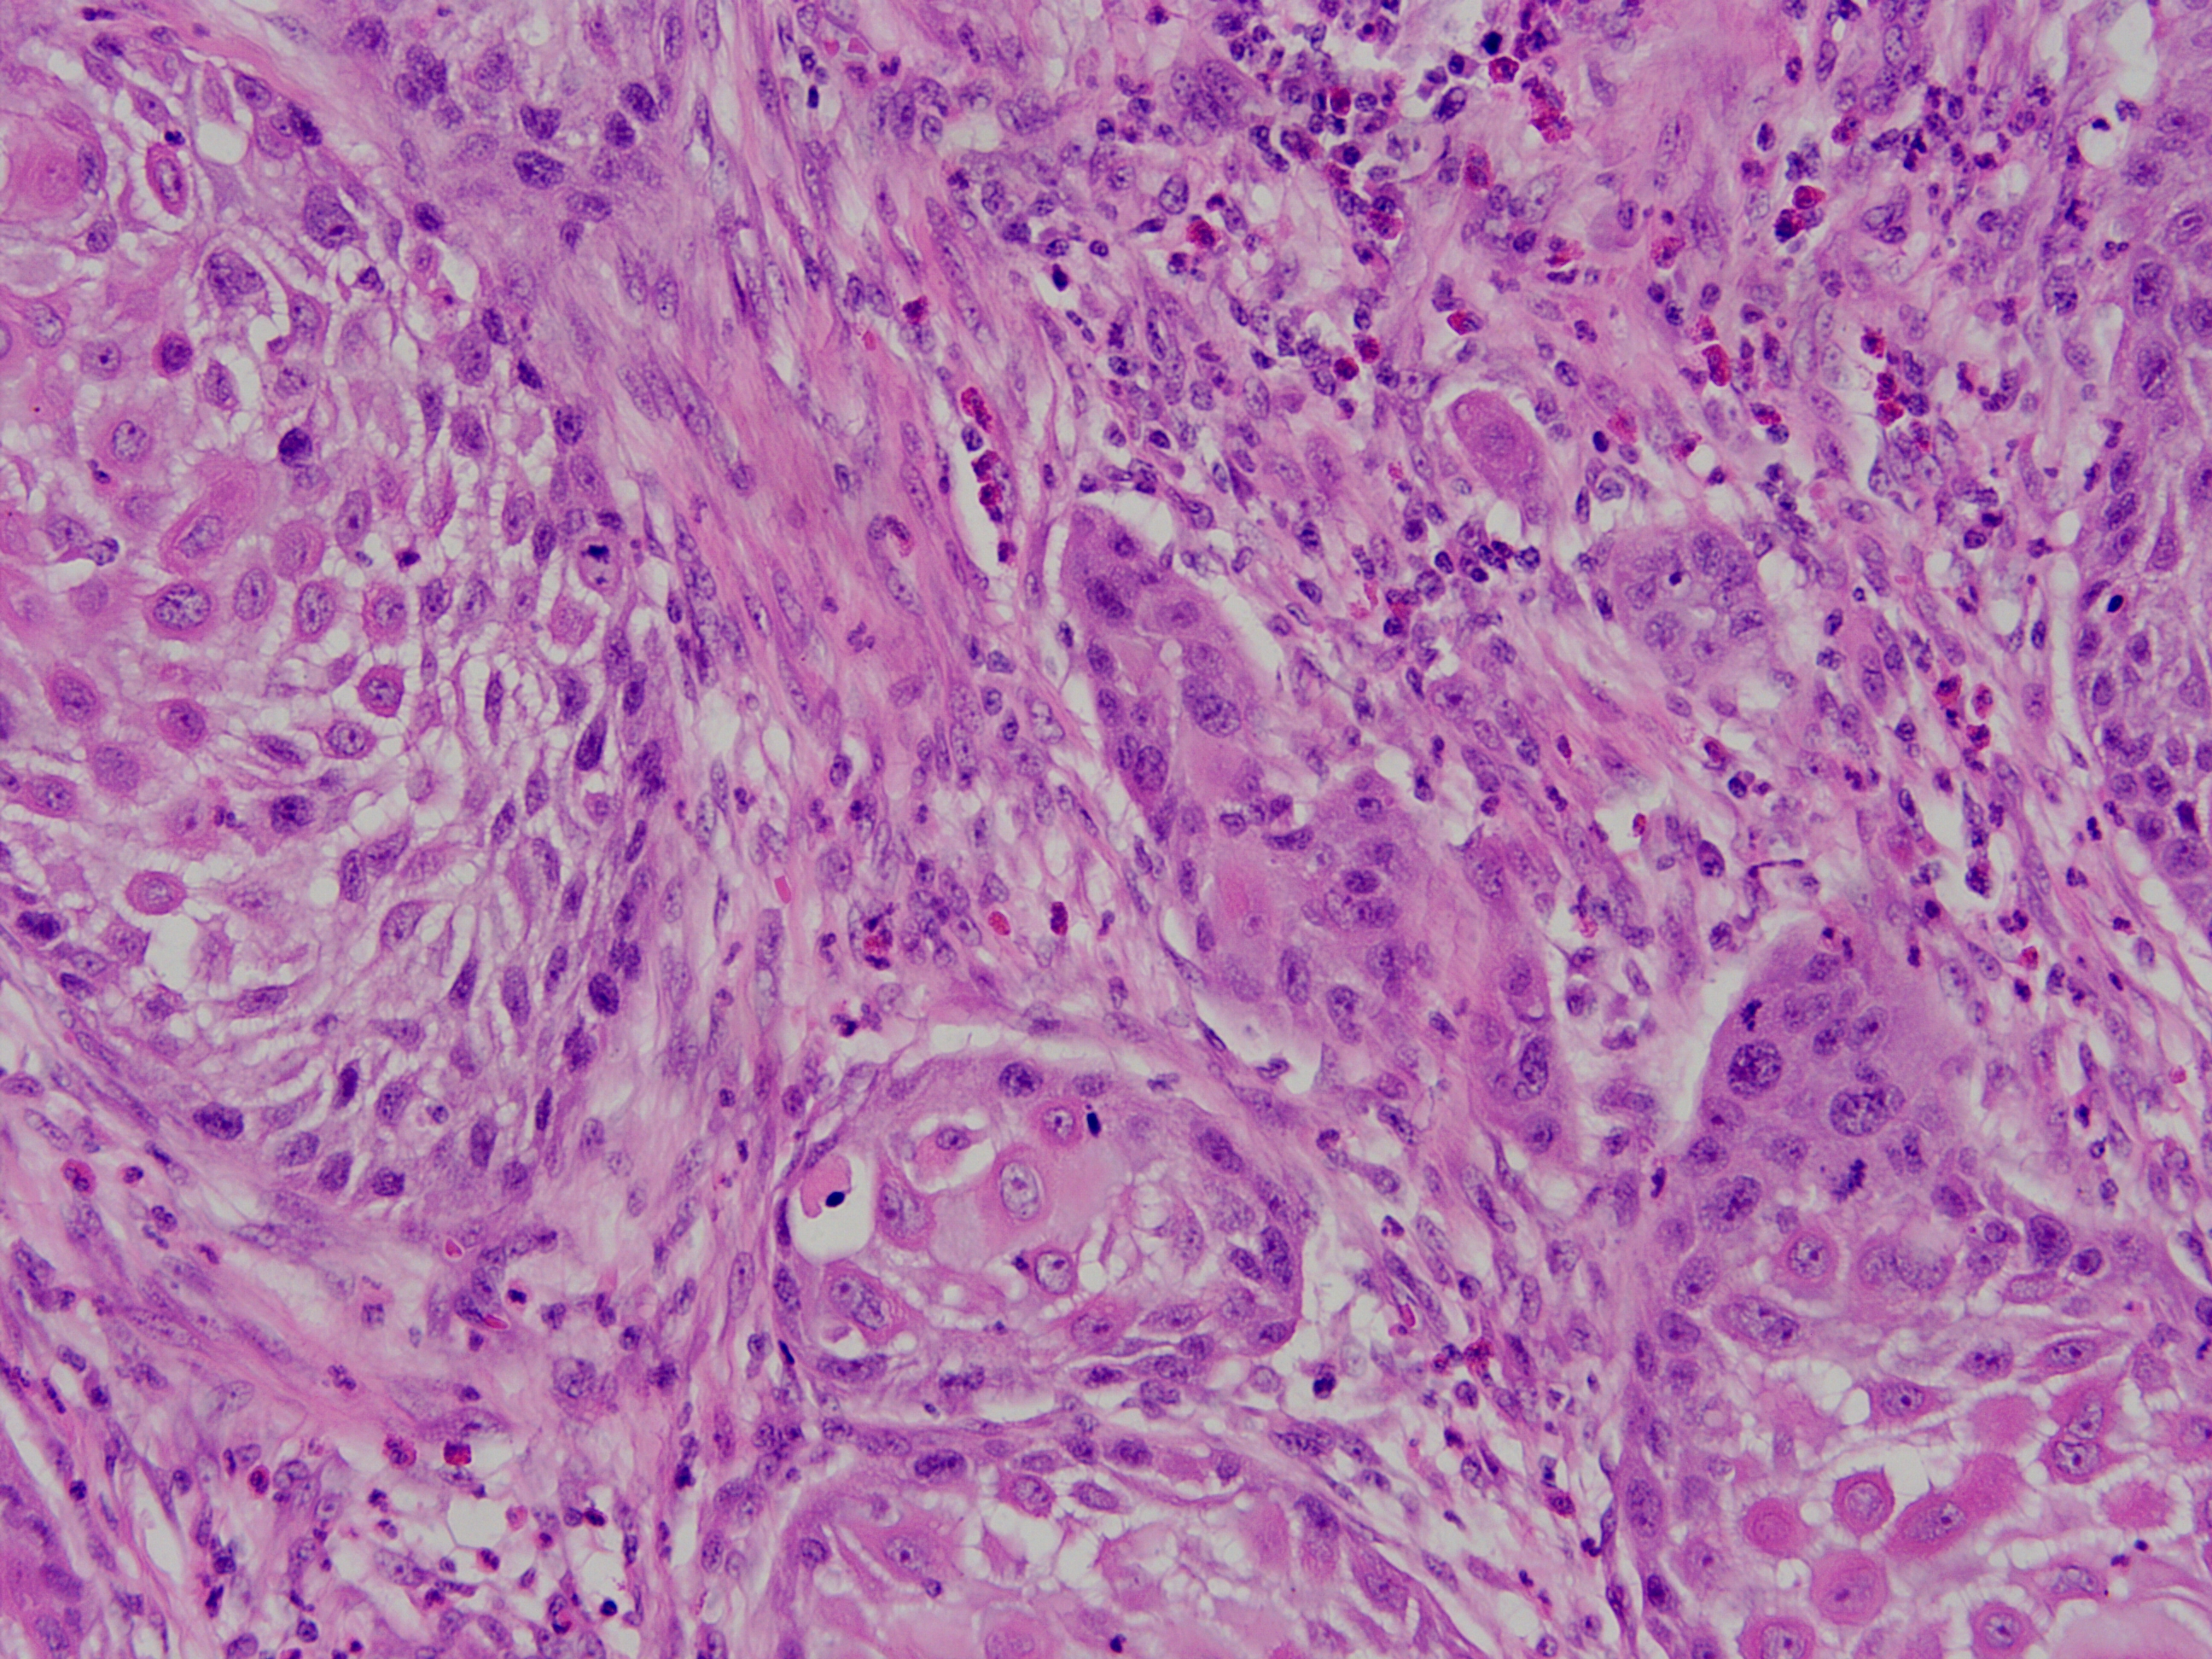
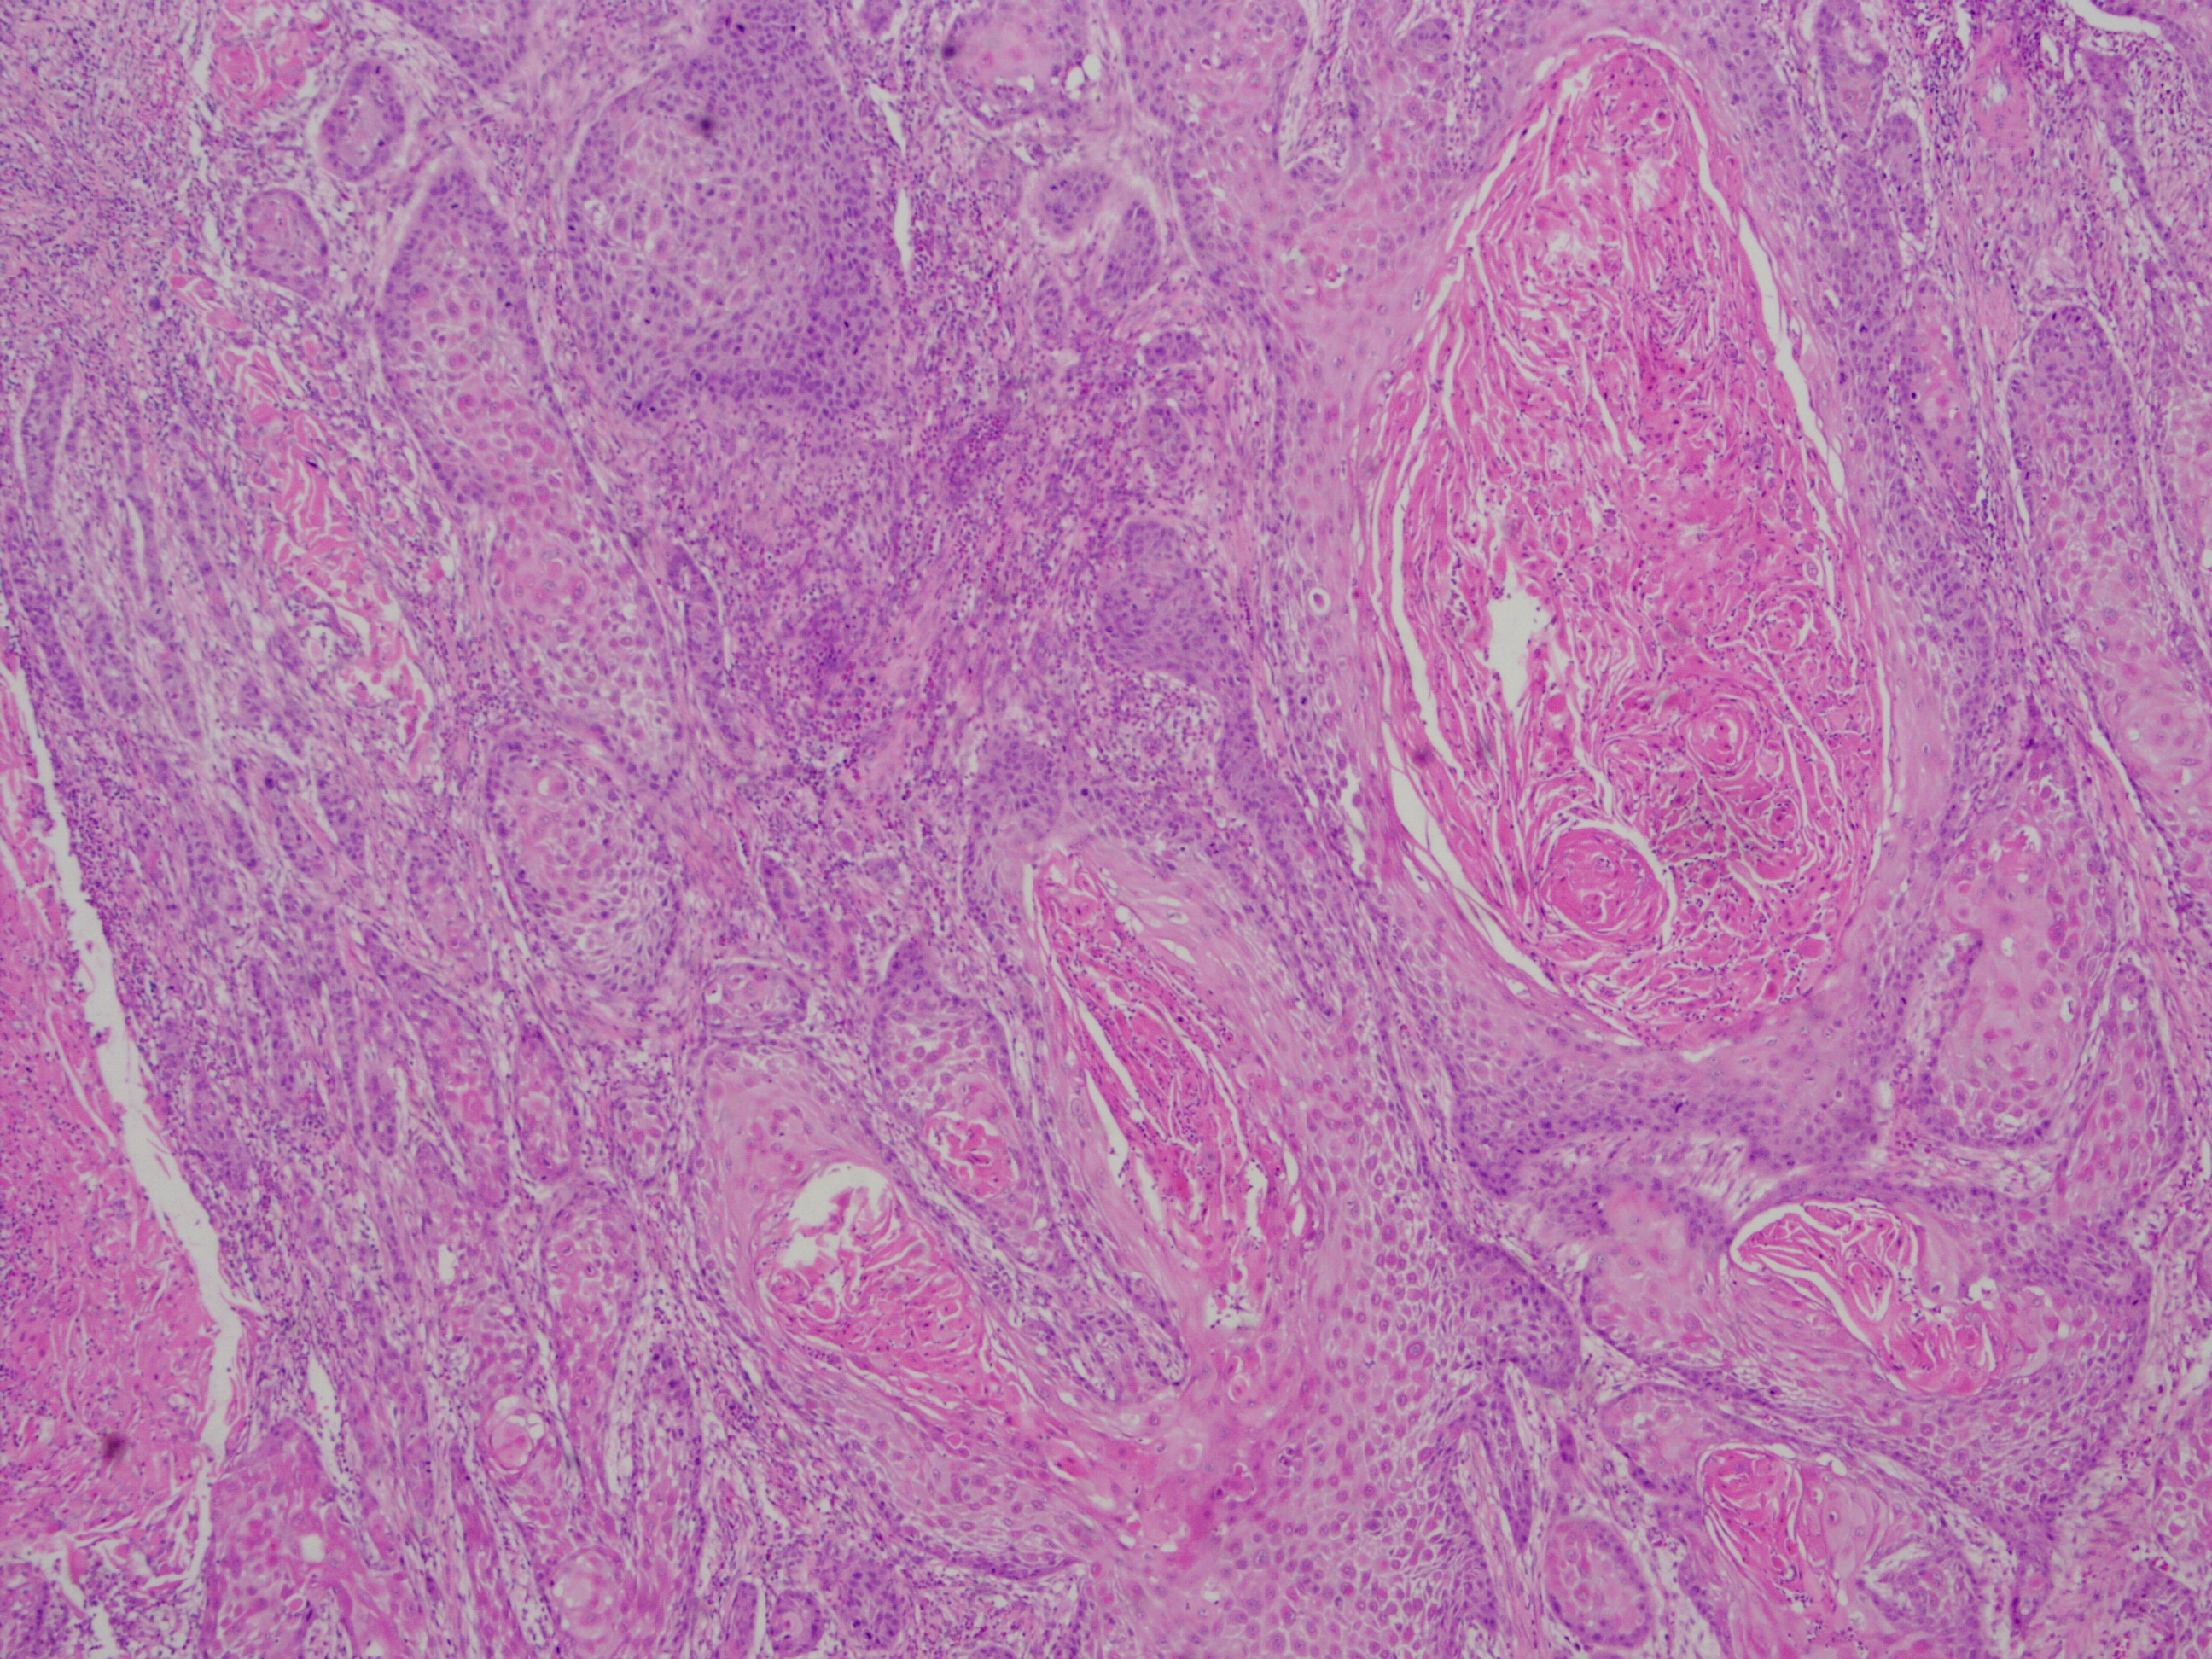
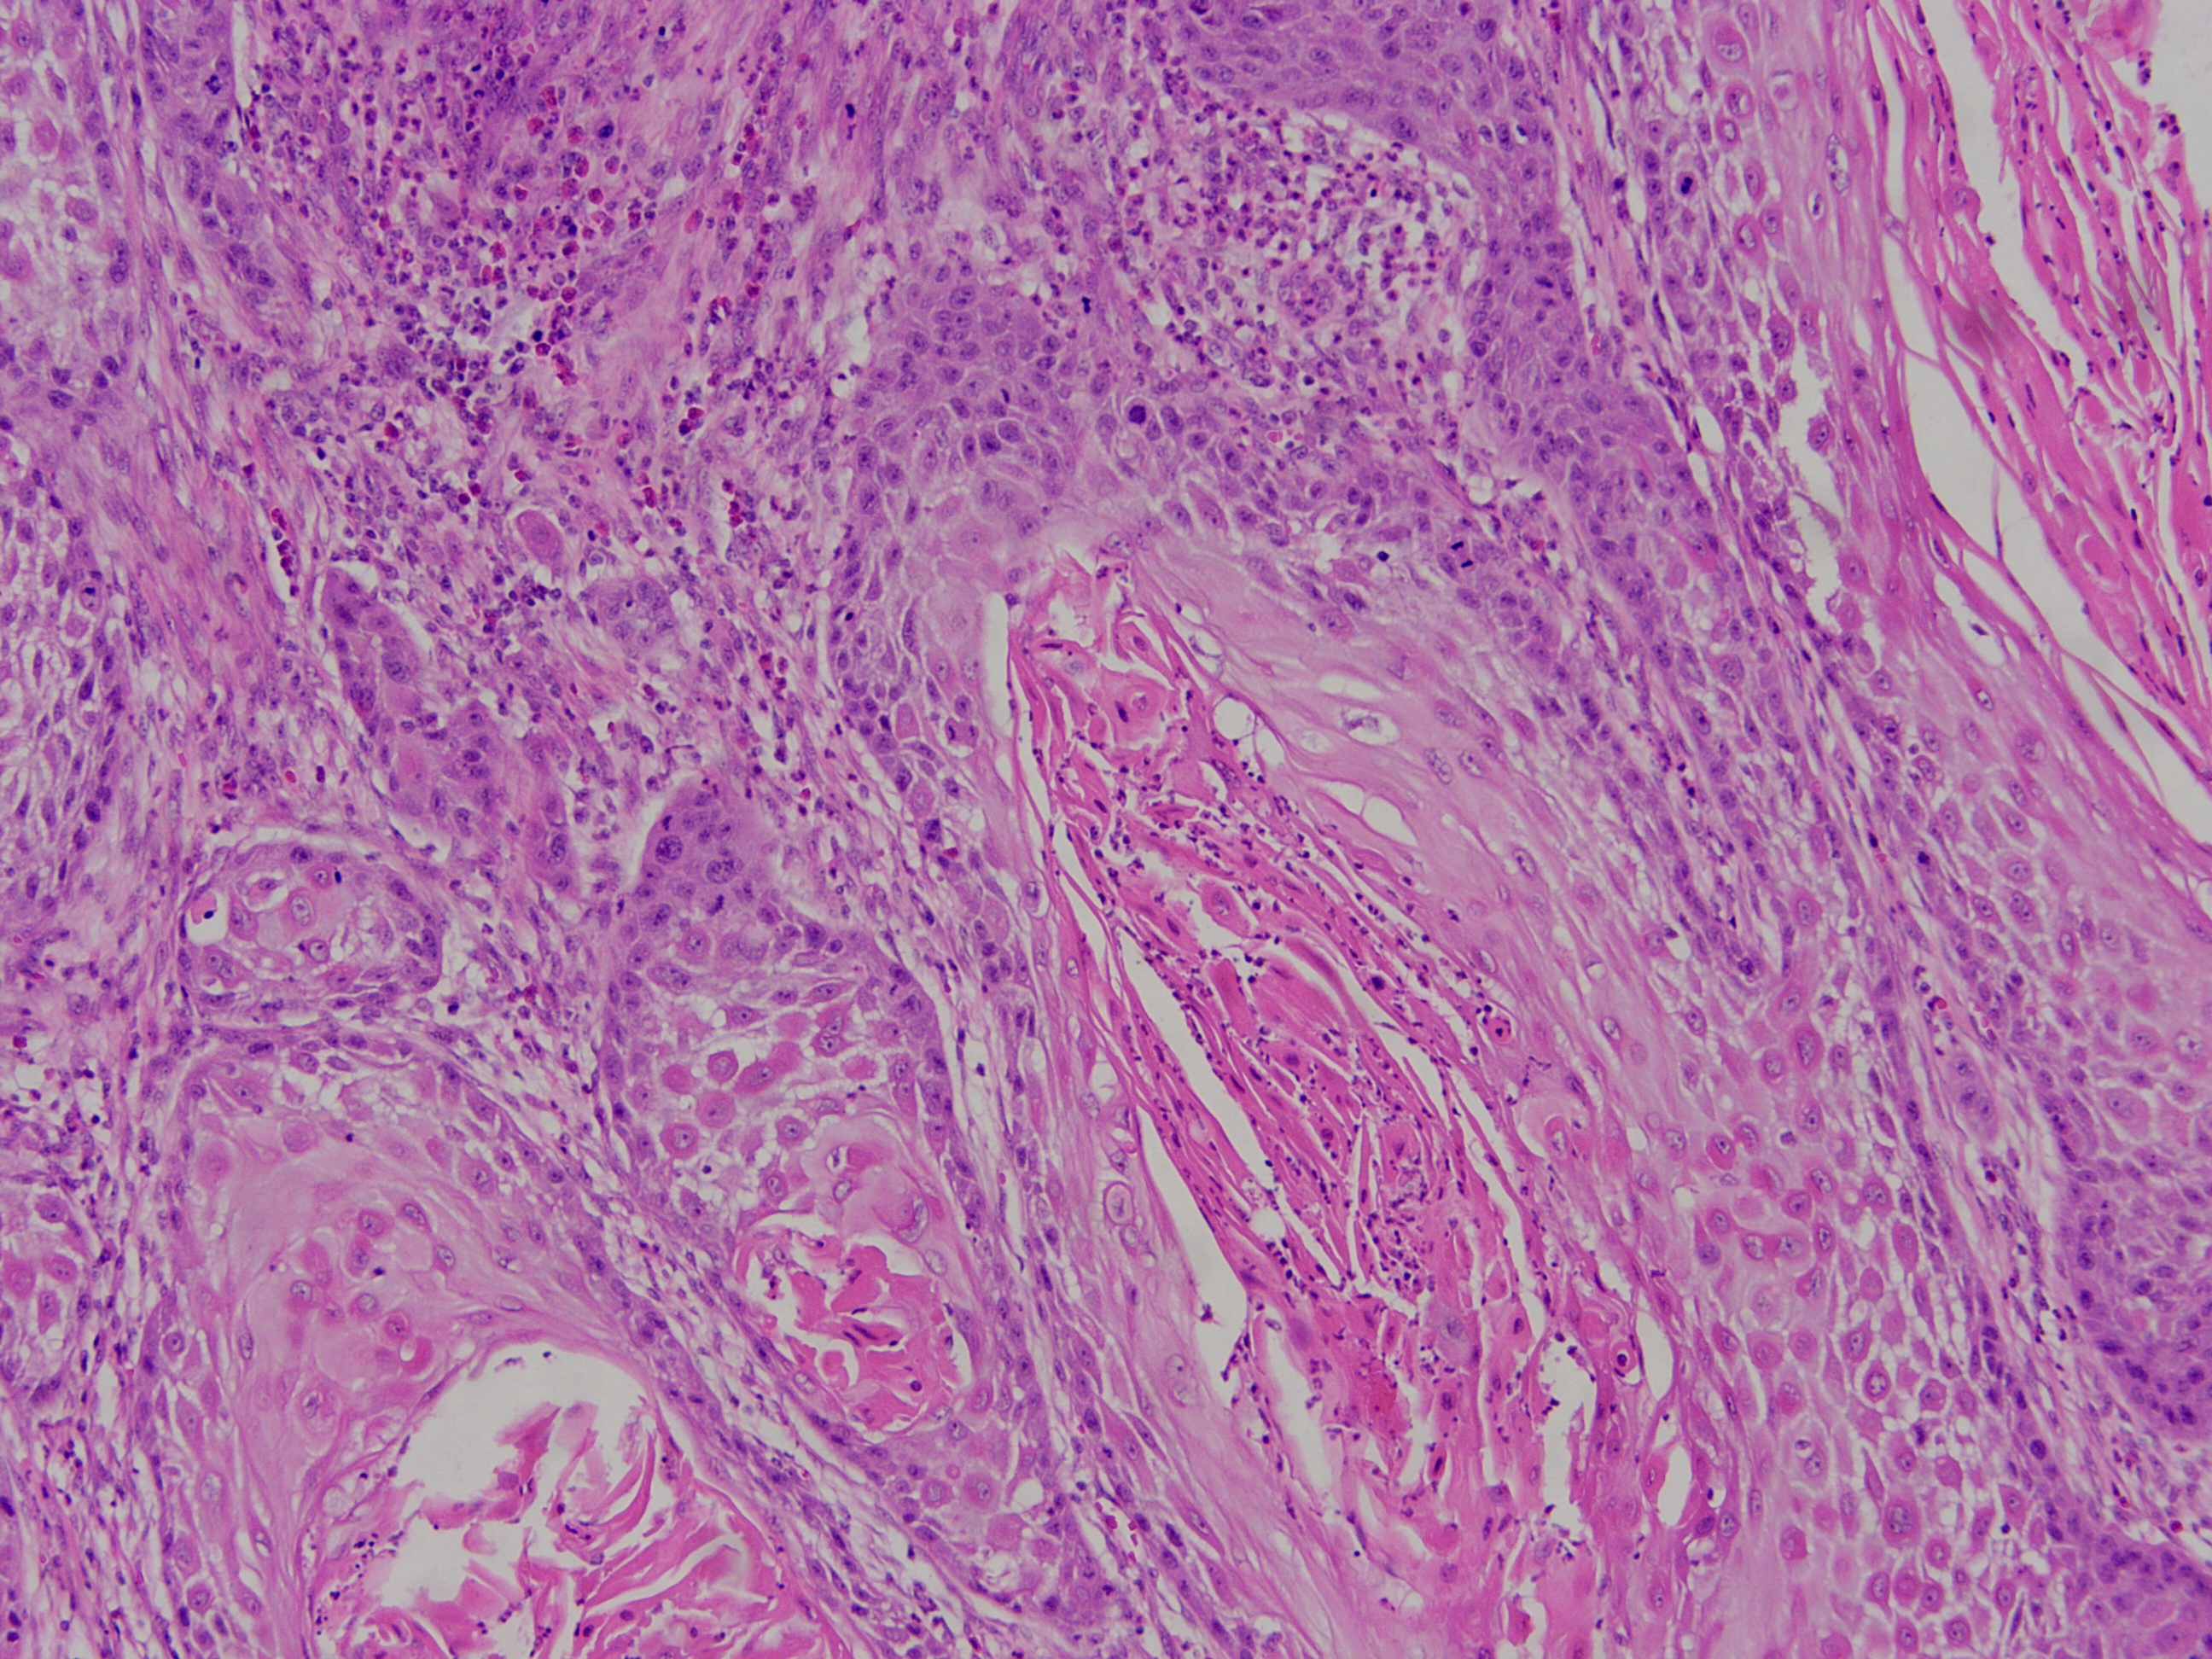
Hematoxylin and eosin section from the gingiva or jaw, with the center of the lesion photographed through the microscope using 20x, 4x and 10x objectives, in that order.
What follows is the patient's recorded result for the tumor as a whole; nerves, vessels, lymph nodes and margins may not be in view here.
Pathology gave a diagnosis of well differentiated oral squamous cell carcinoma. The record does not list vascular invasion, perineural invasion or metastasis to head and neck lymph nodes. The surgical margin was negative.